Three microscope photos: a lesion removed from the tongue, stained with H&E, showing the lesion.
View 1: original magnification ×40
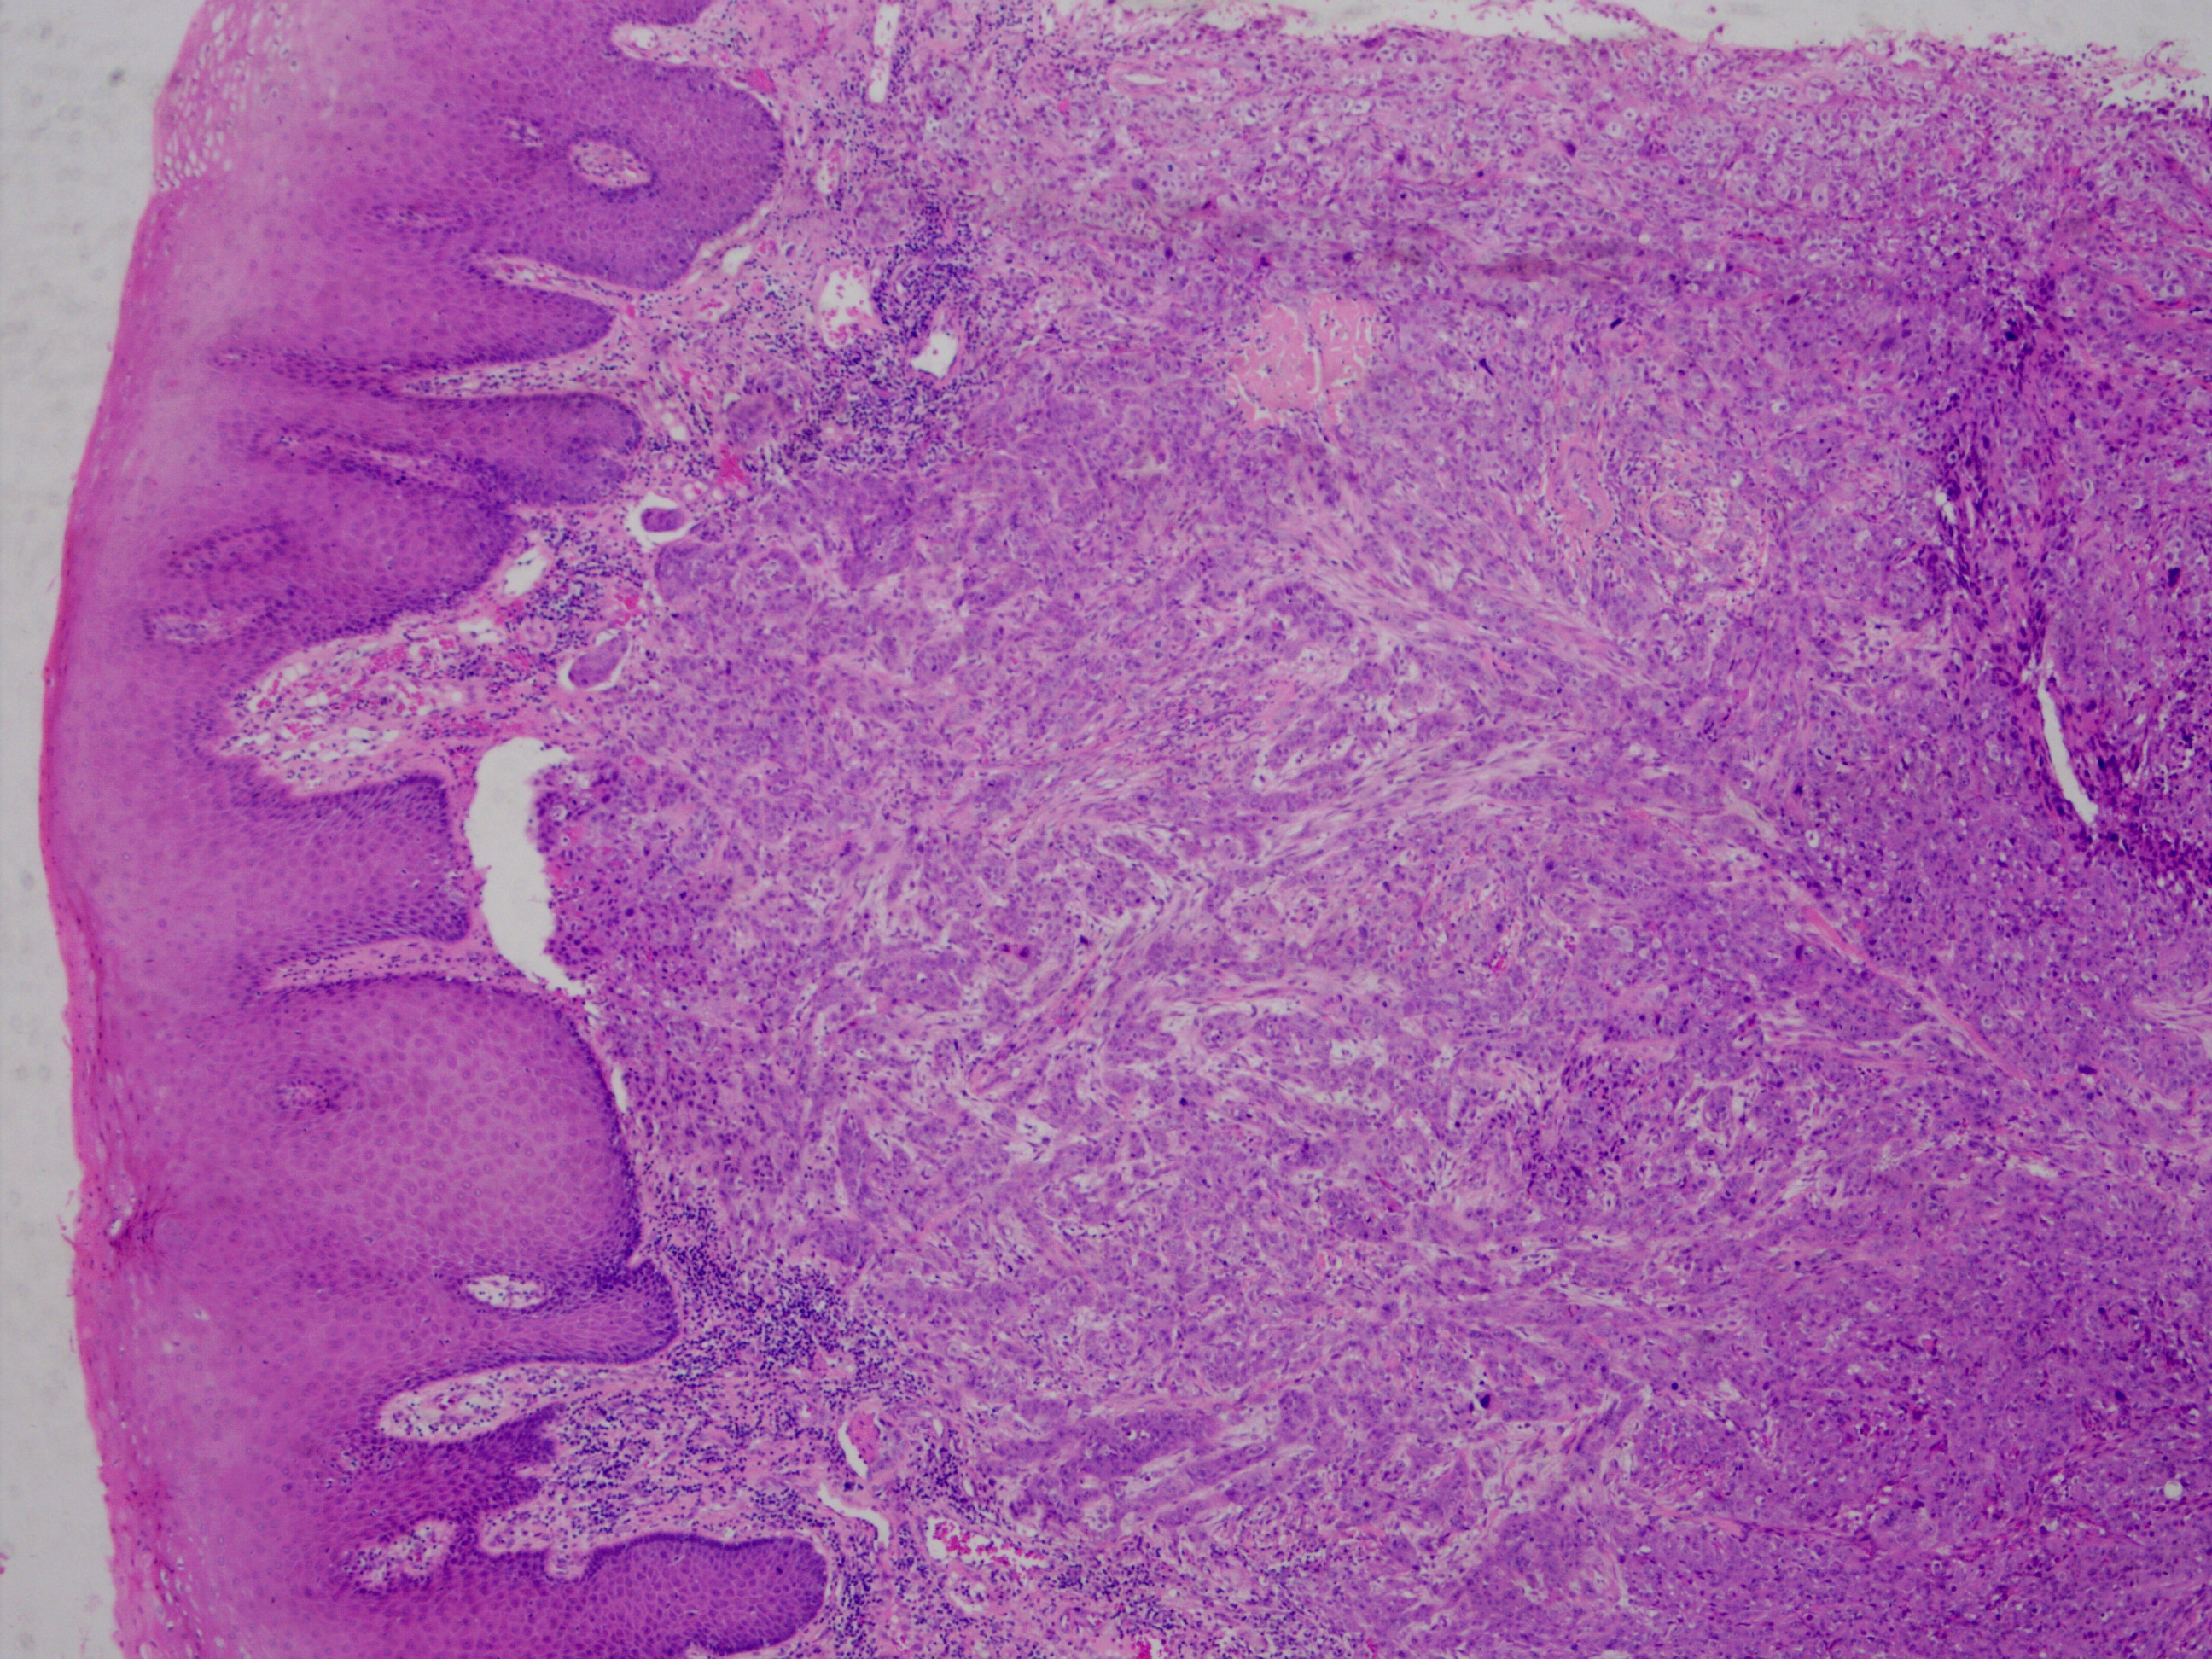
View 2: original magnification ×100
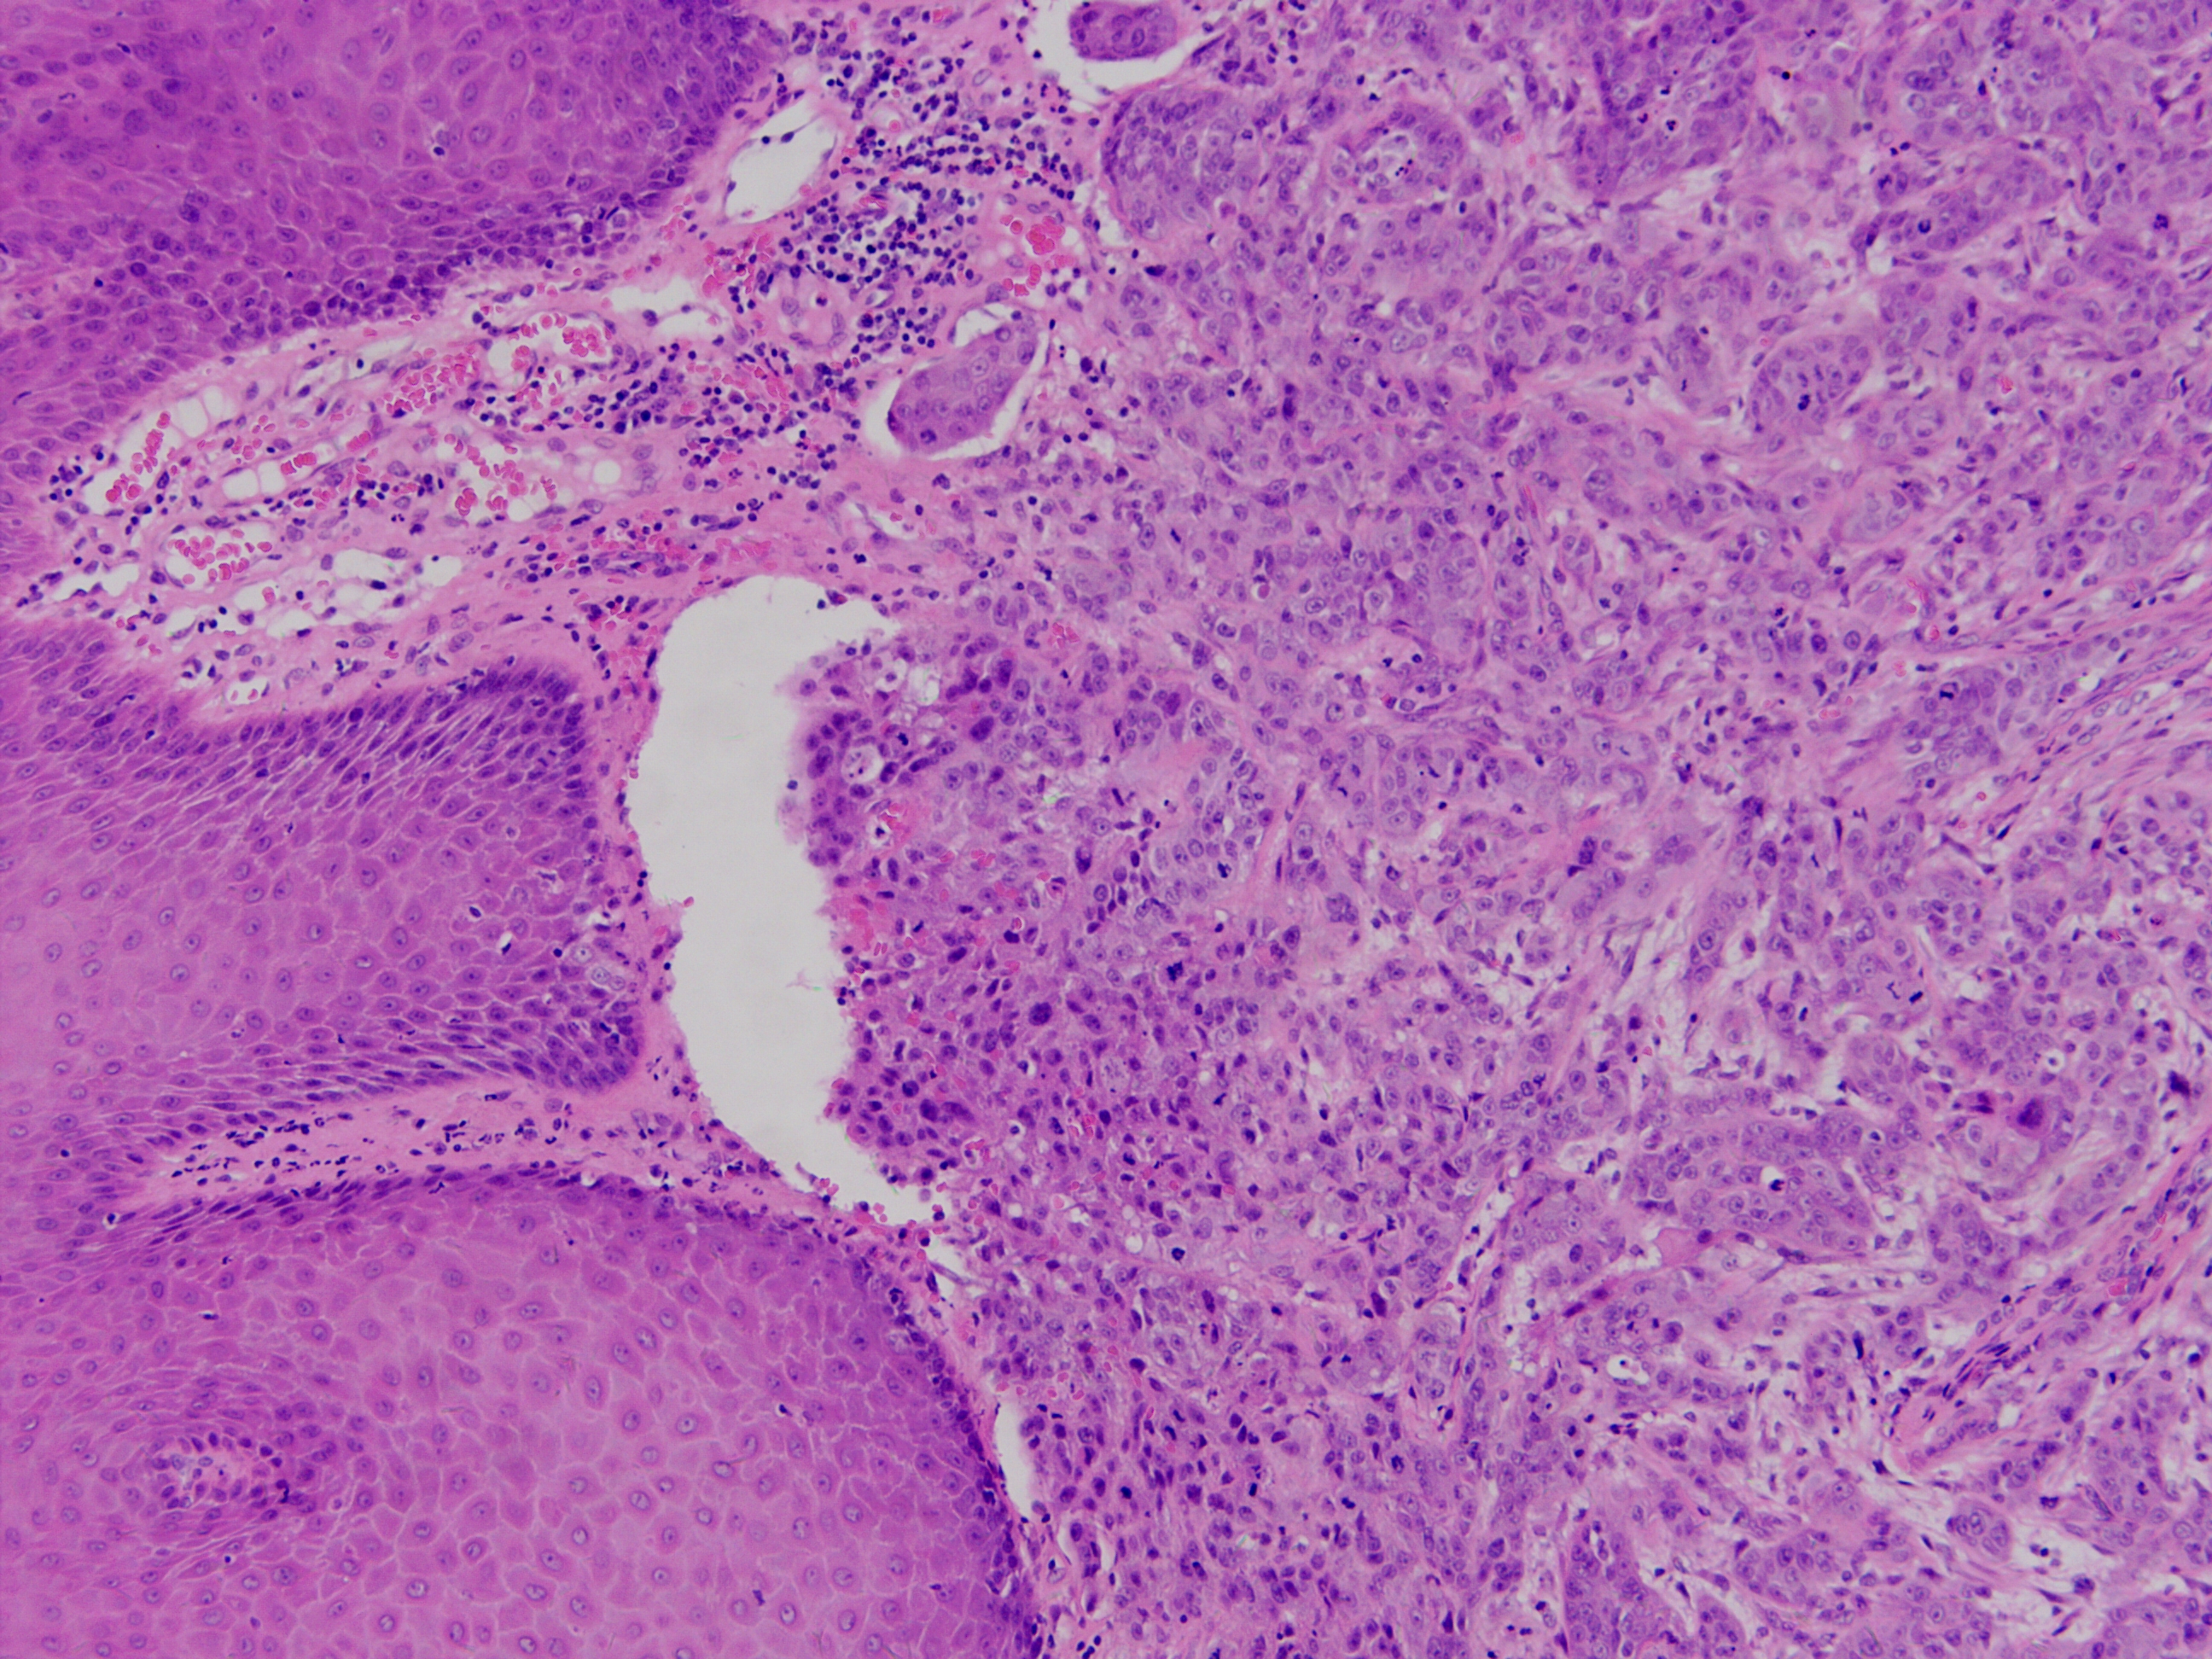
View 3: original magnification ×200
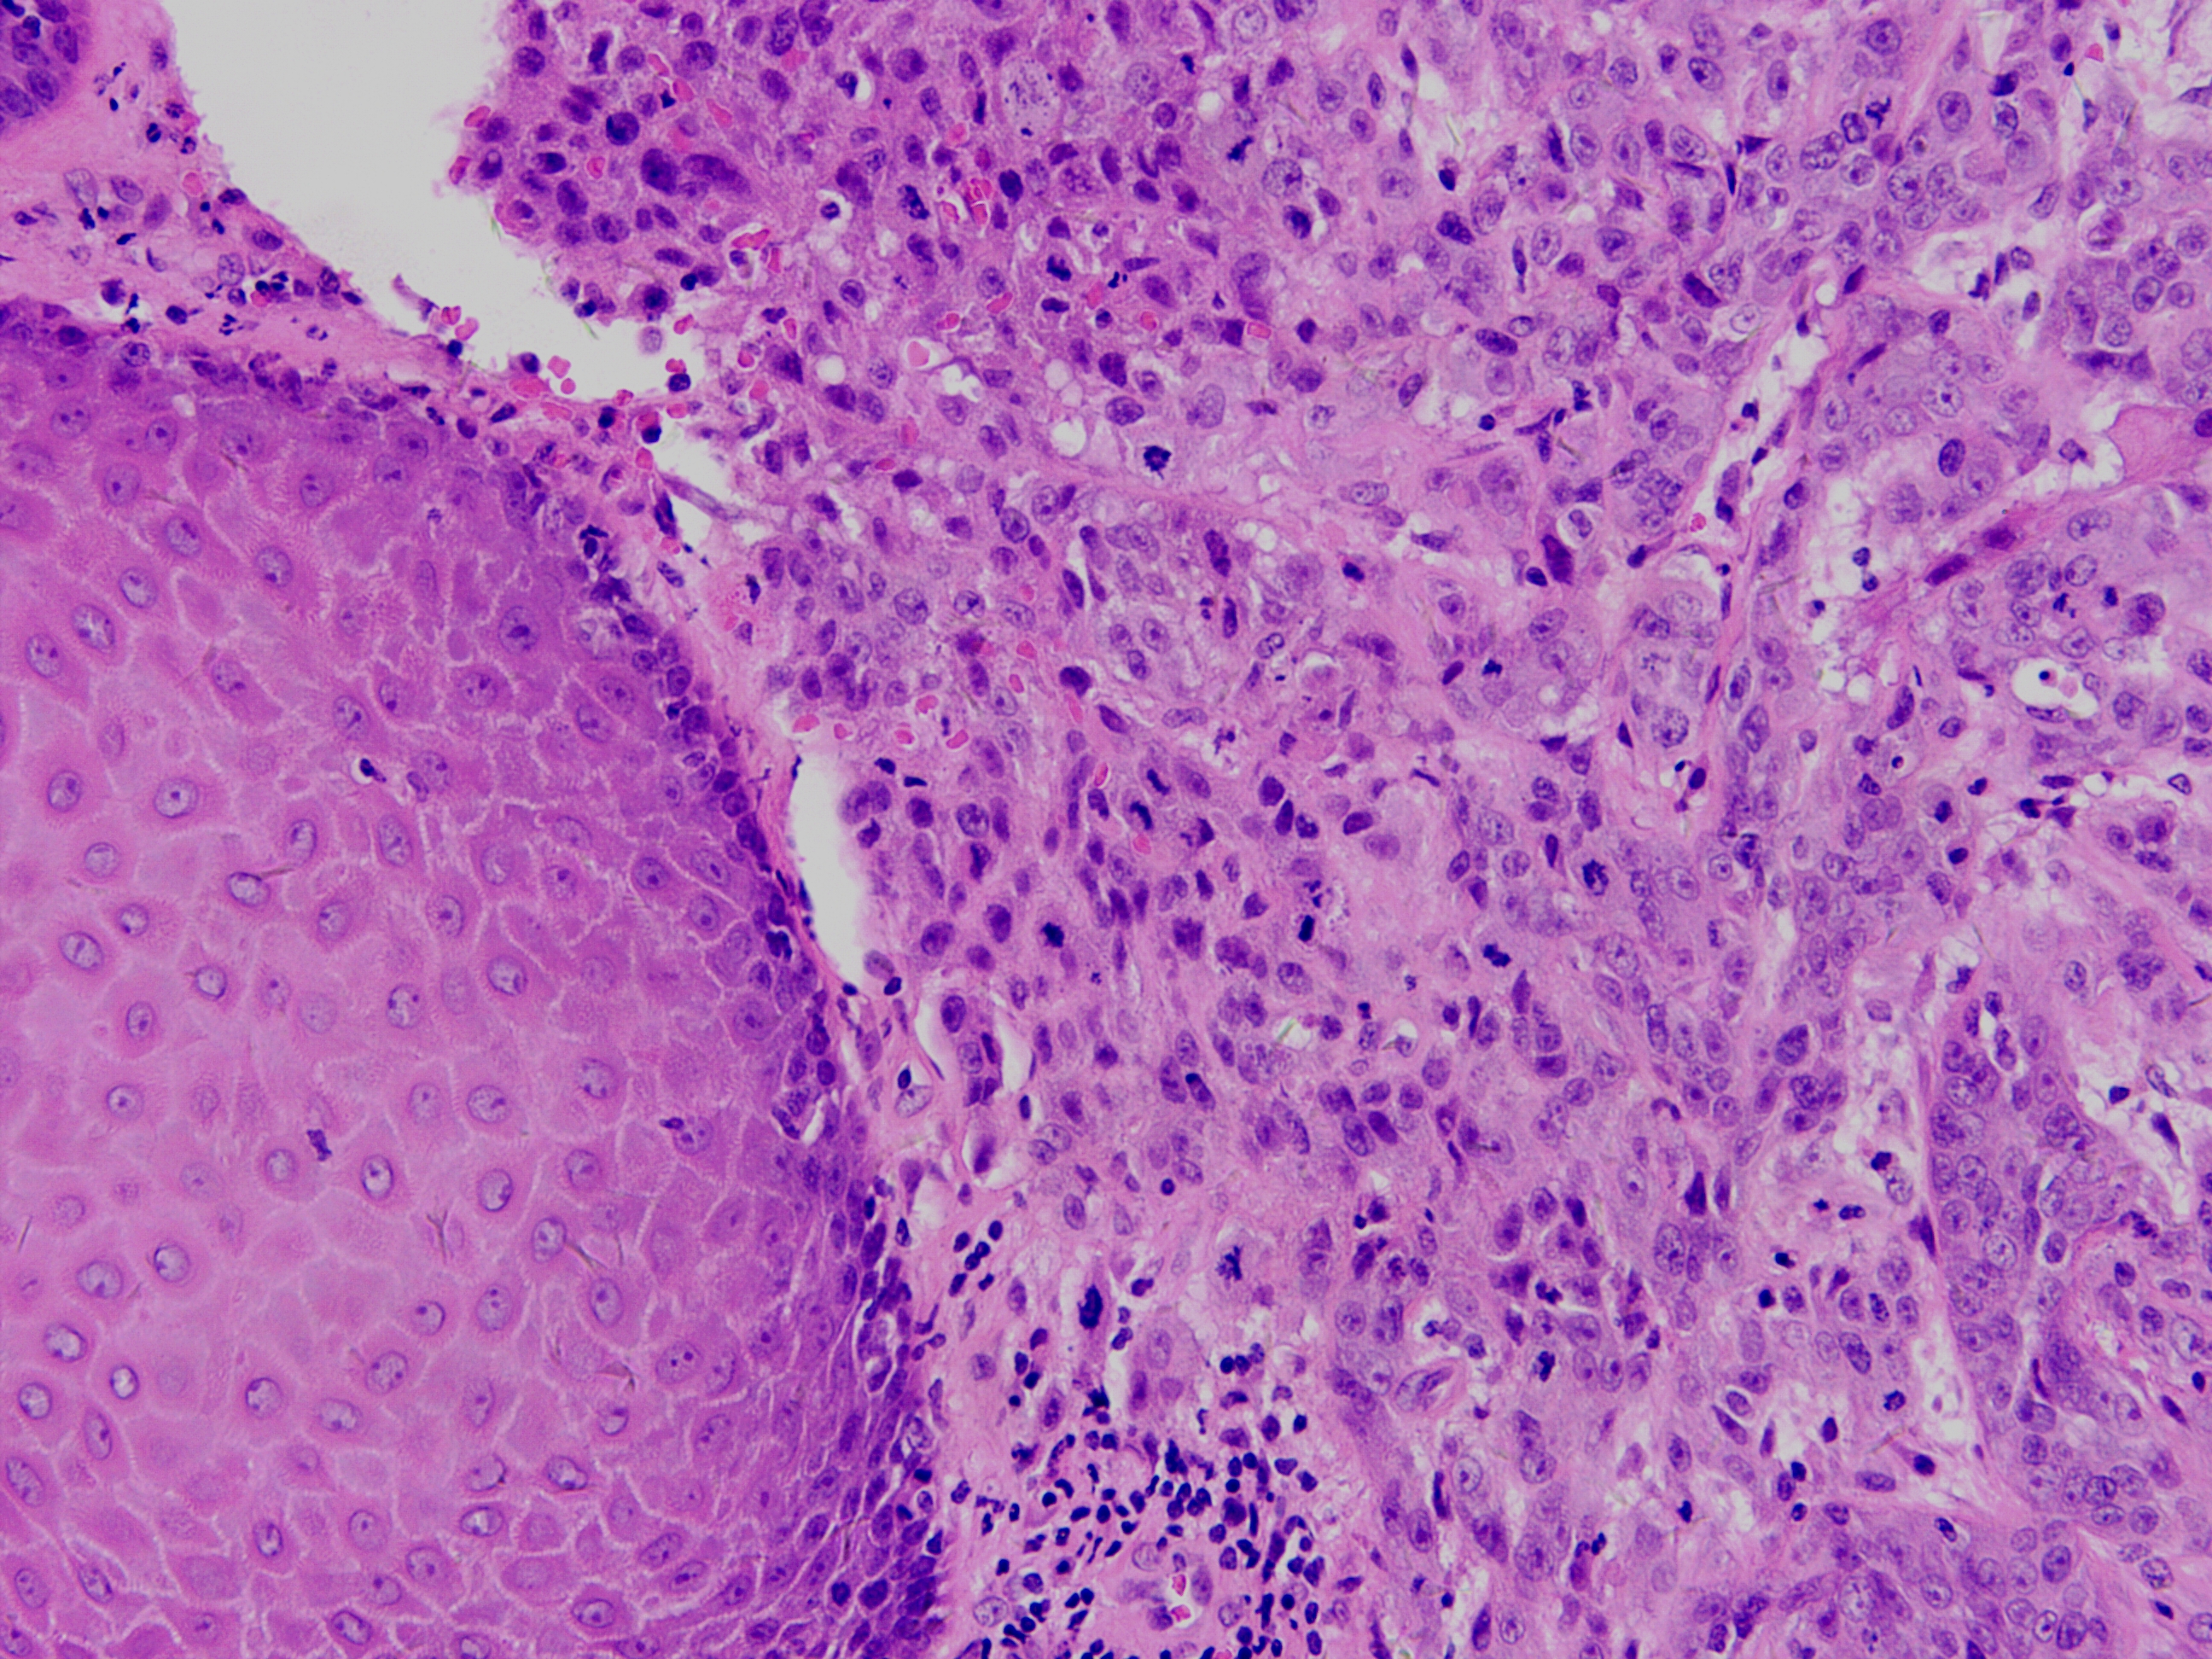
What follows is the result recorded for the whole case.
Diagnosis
Moderately differentiated oral squamous cell carcinoma.